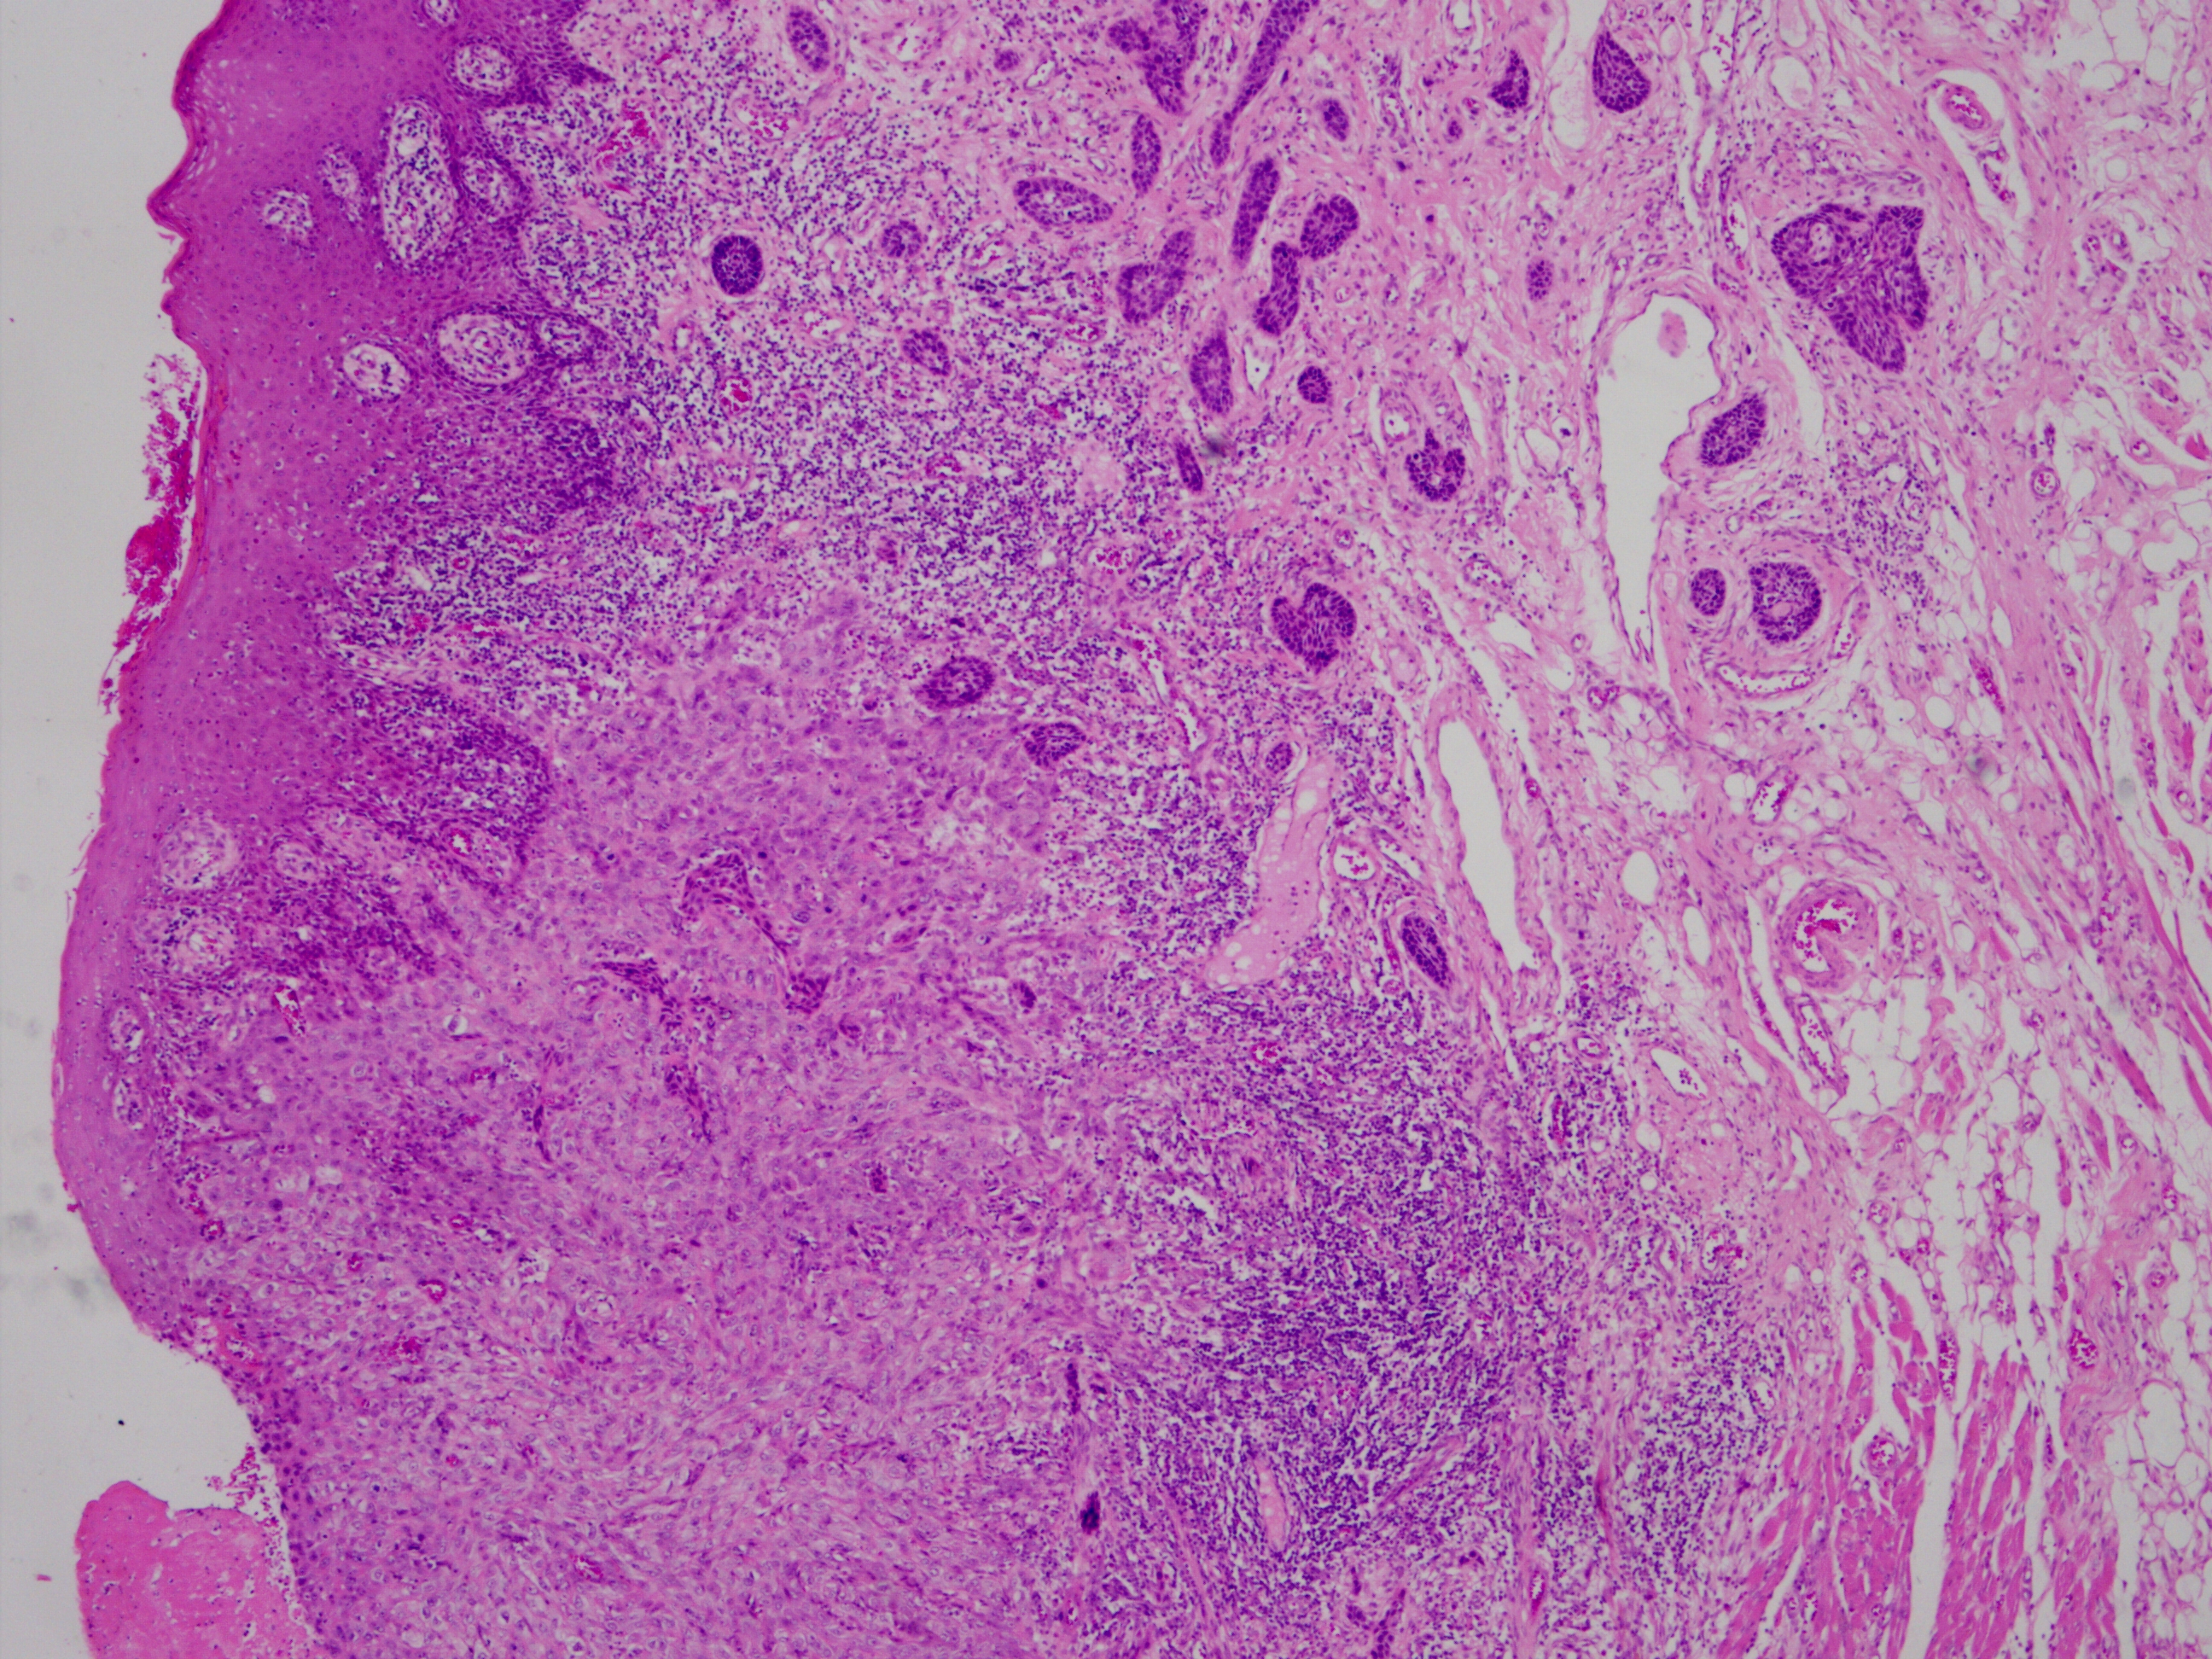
Above: original magnification x40.
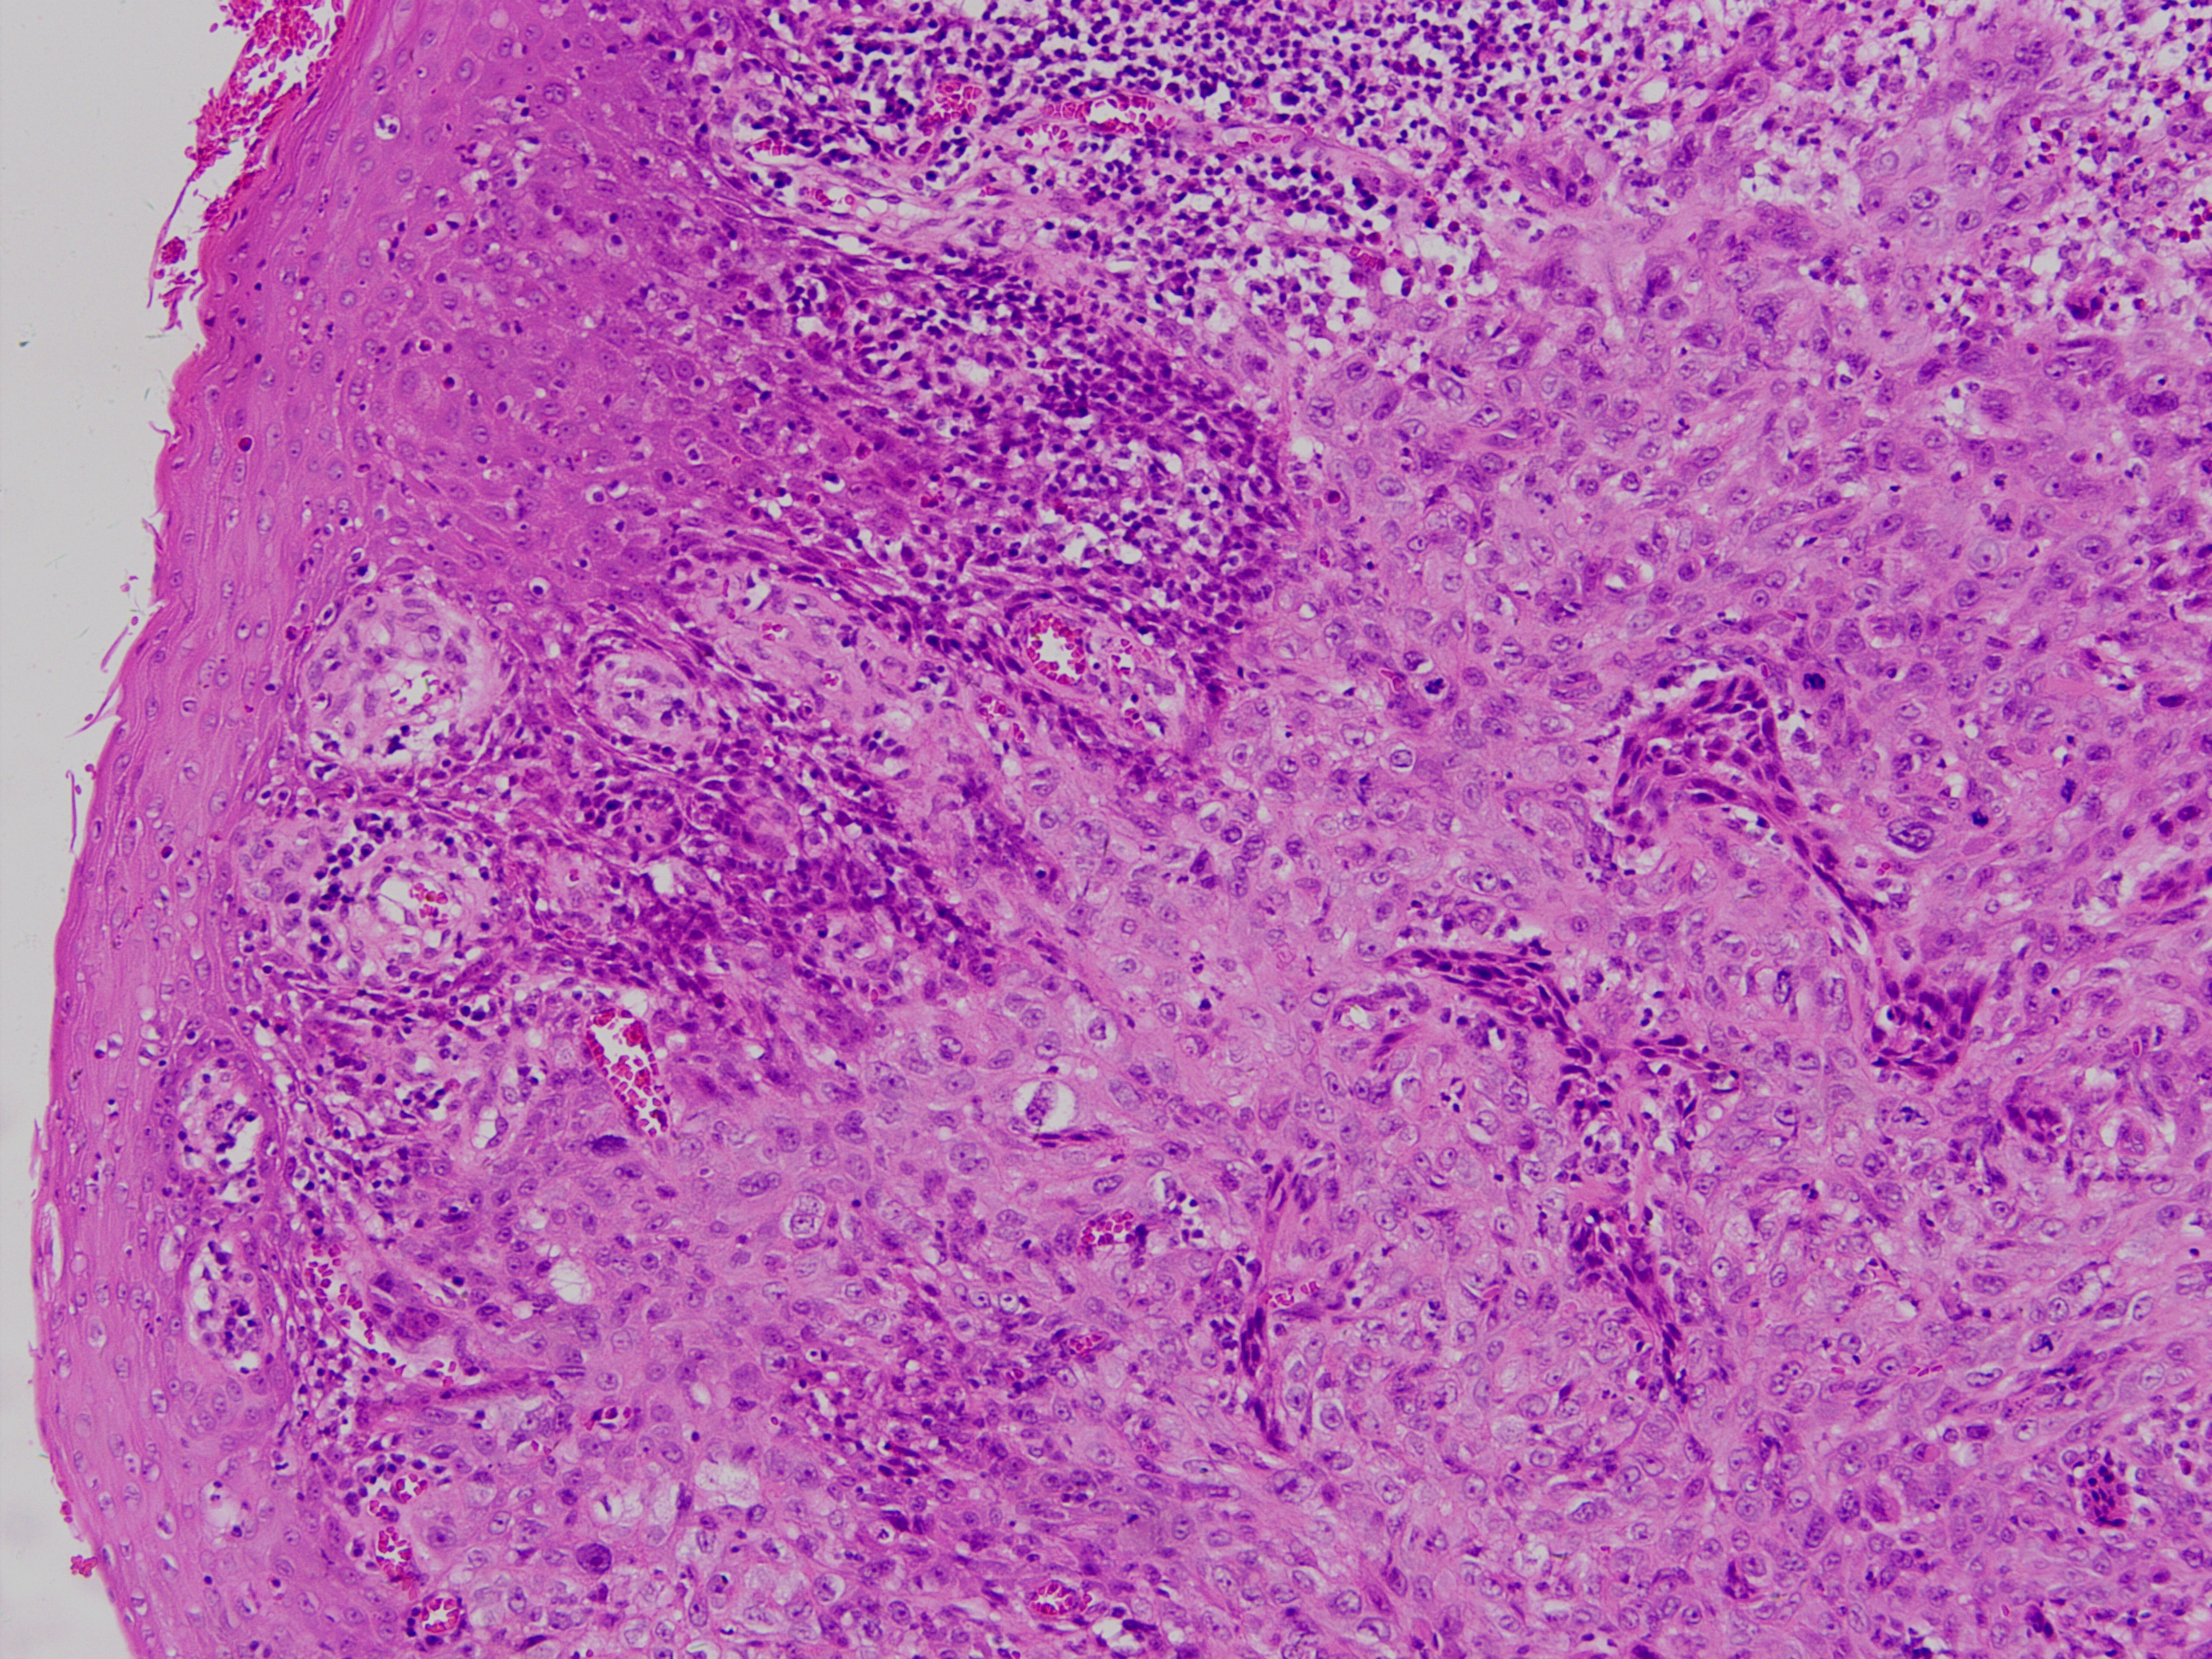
Above: original magnification x100.
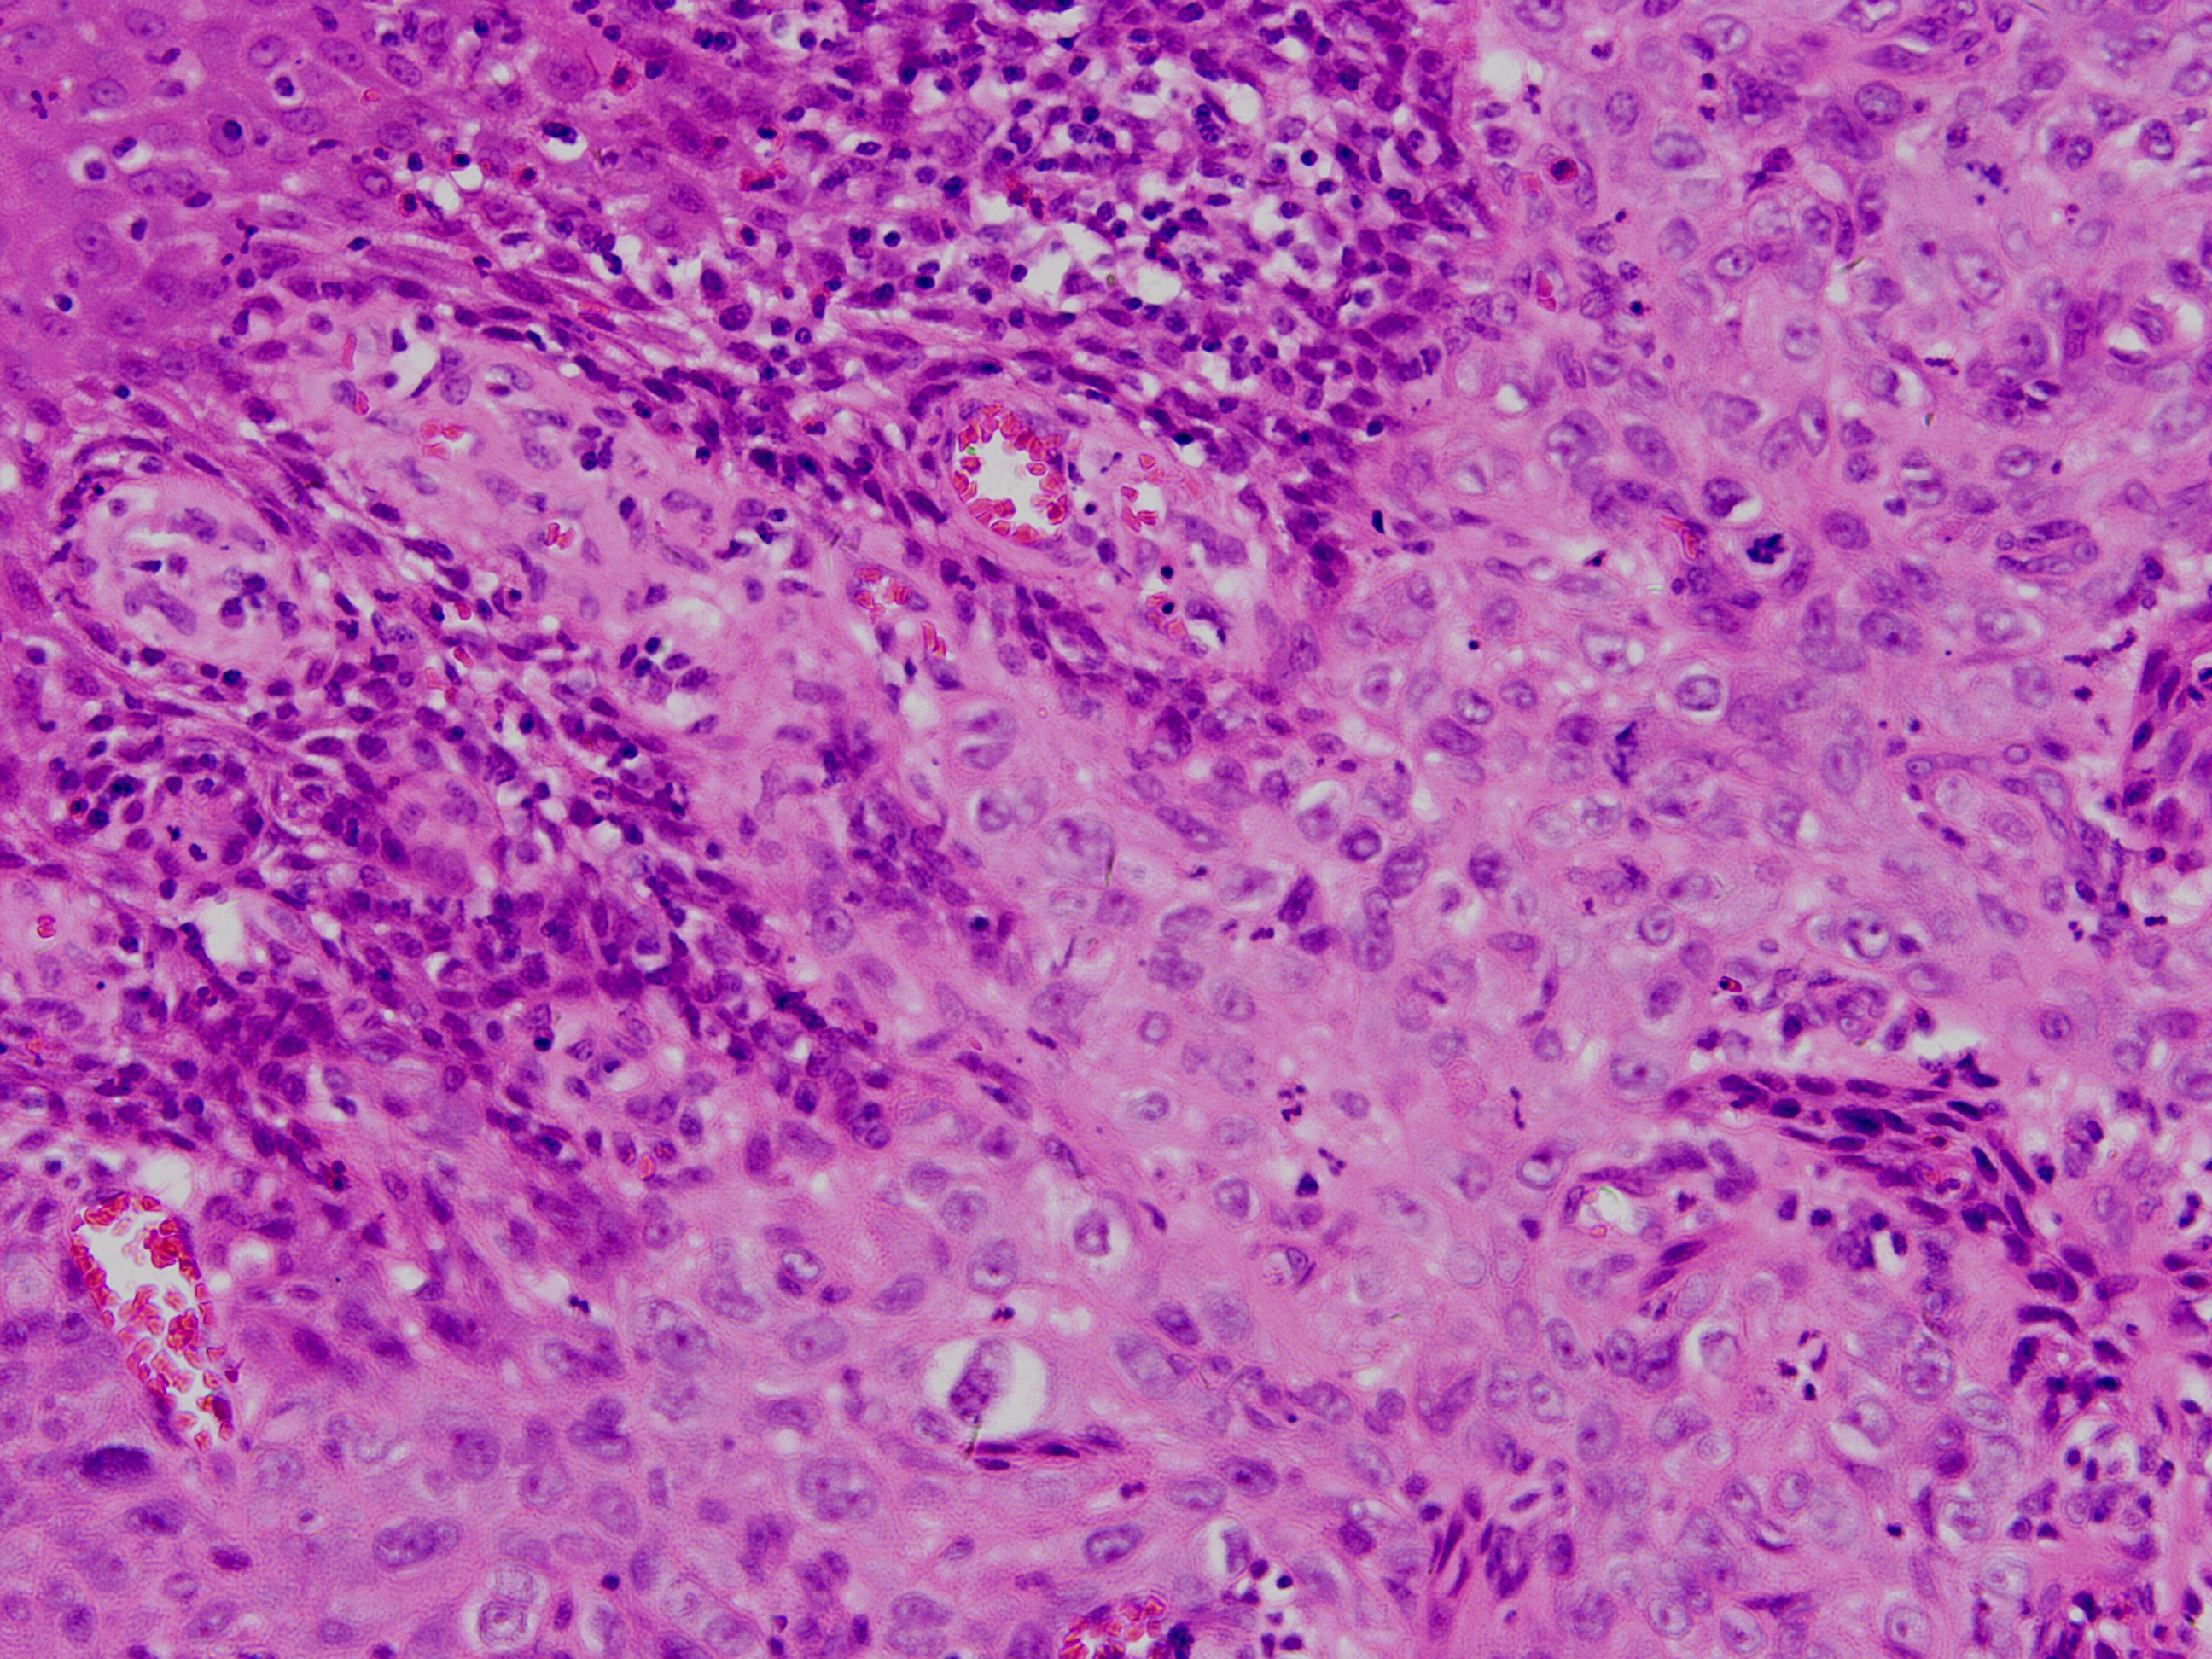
Above: original magnification x200.
H&E section from the tongue showing the lesion.
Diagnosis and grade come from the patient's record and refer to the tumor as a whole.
The patient's tumor was reported as oral squamous cell carcinoma, poorly differentiated.